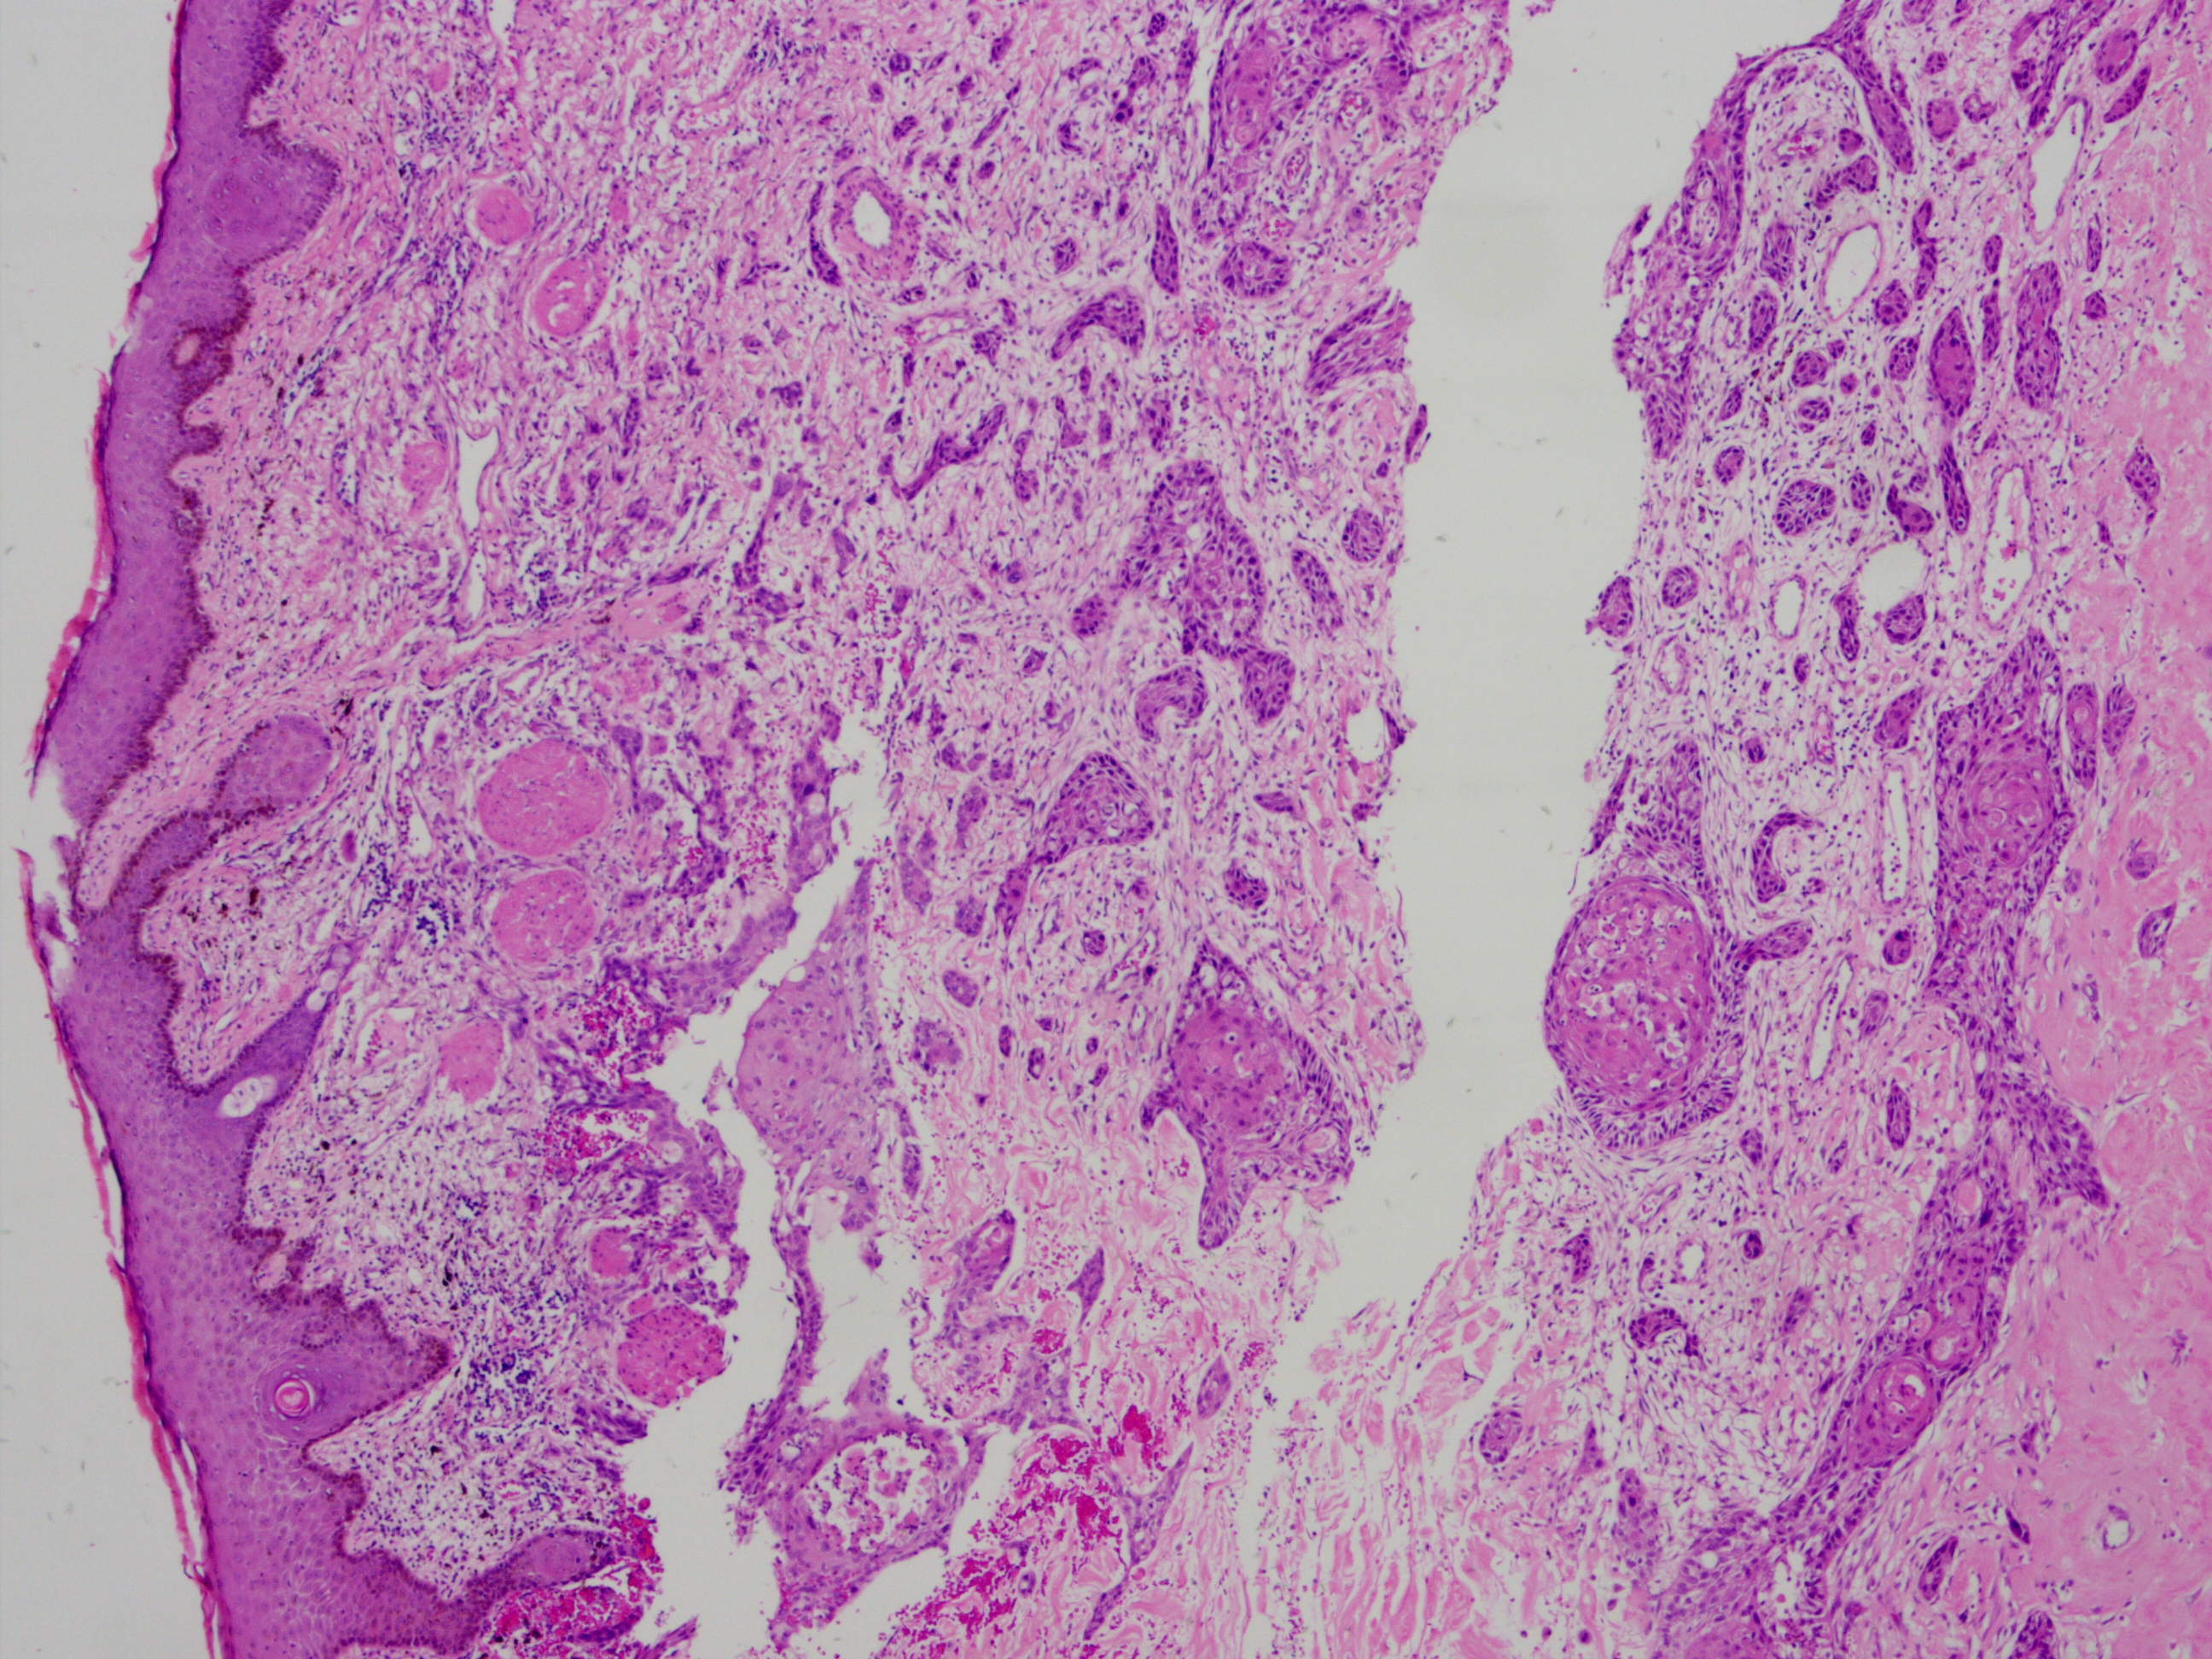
Figure 1. H&E, ×40.
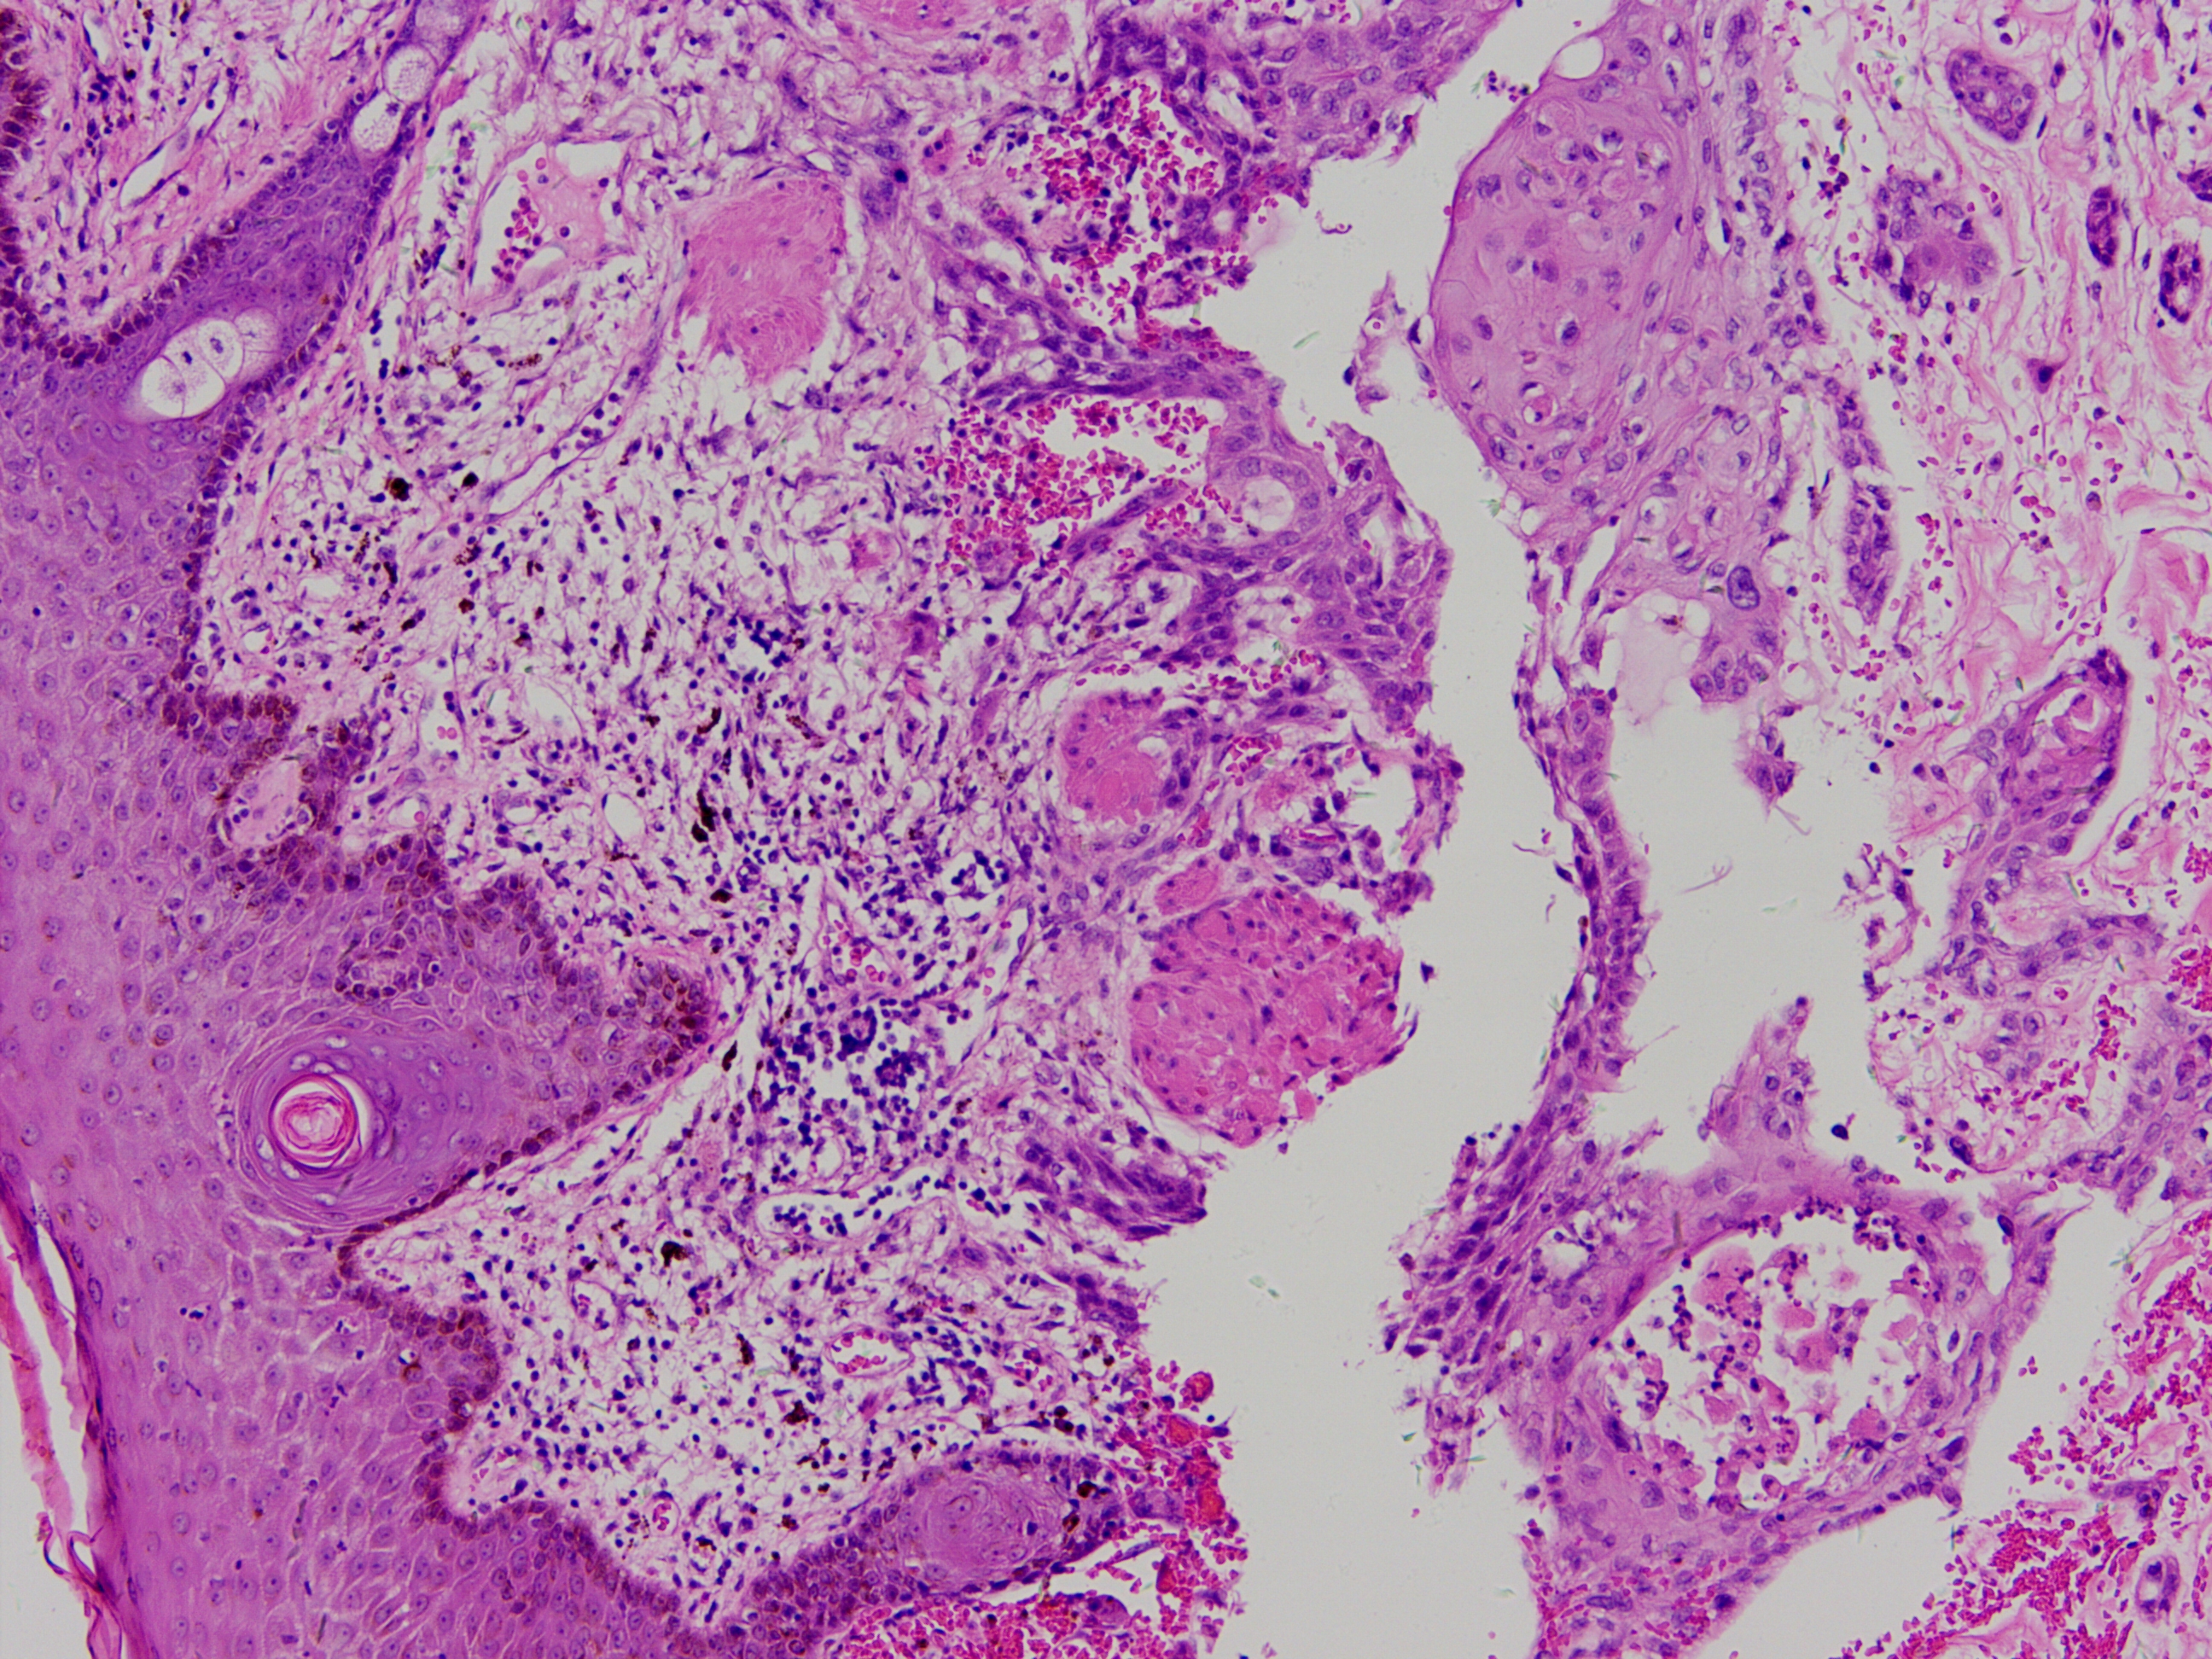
Figure 2. H&E, ×100.
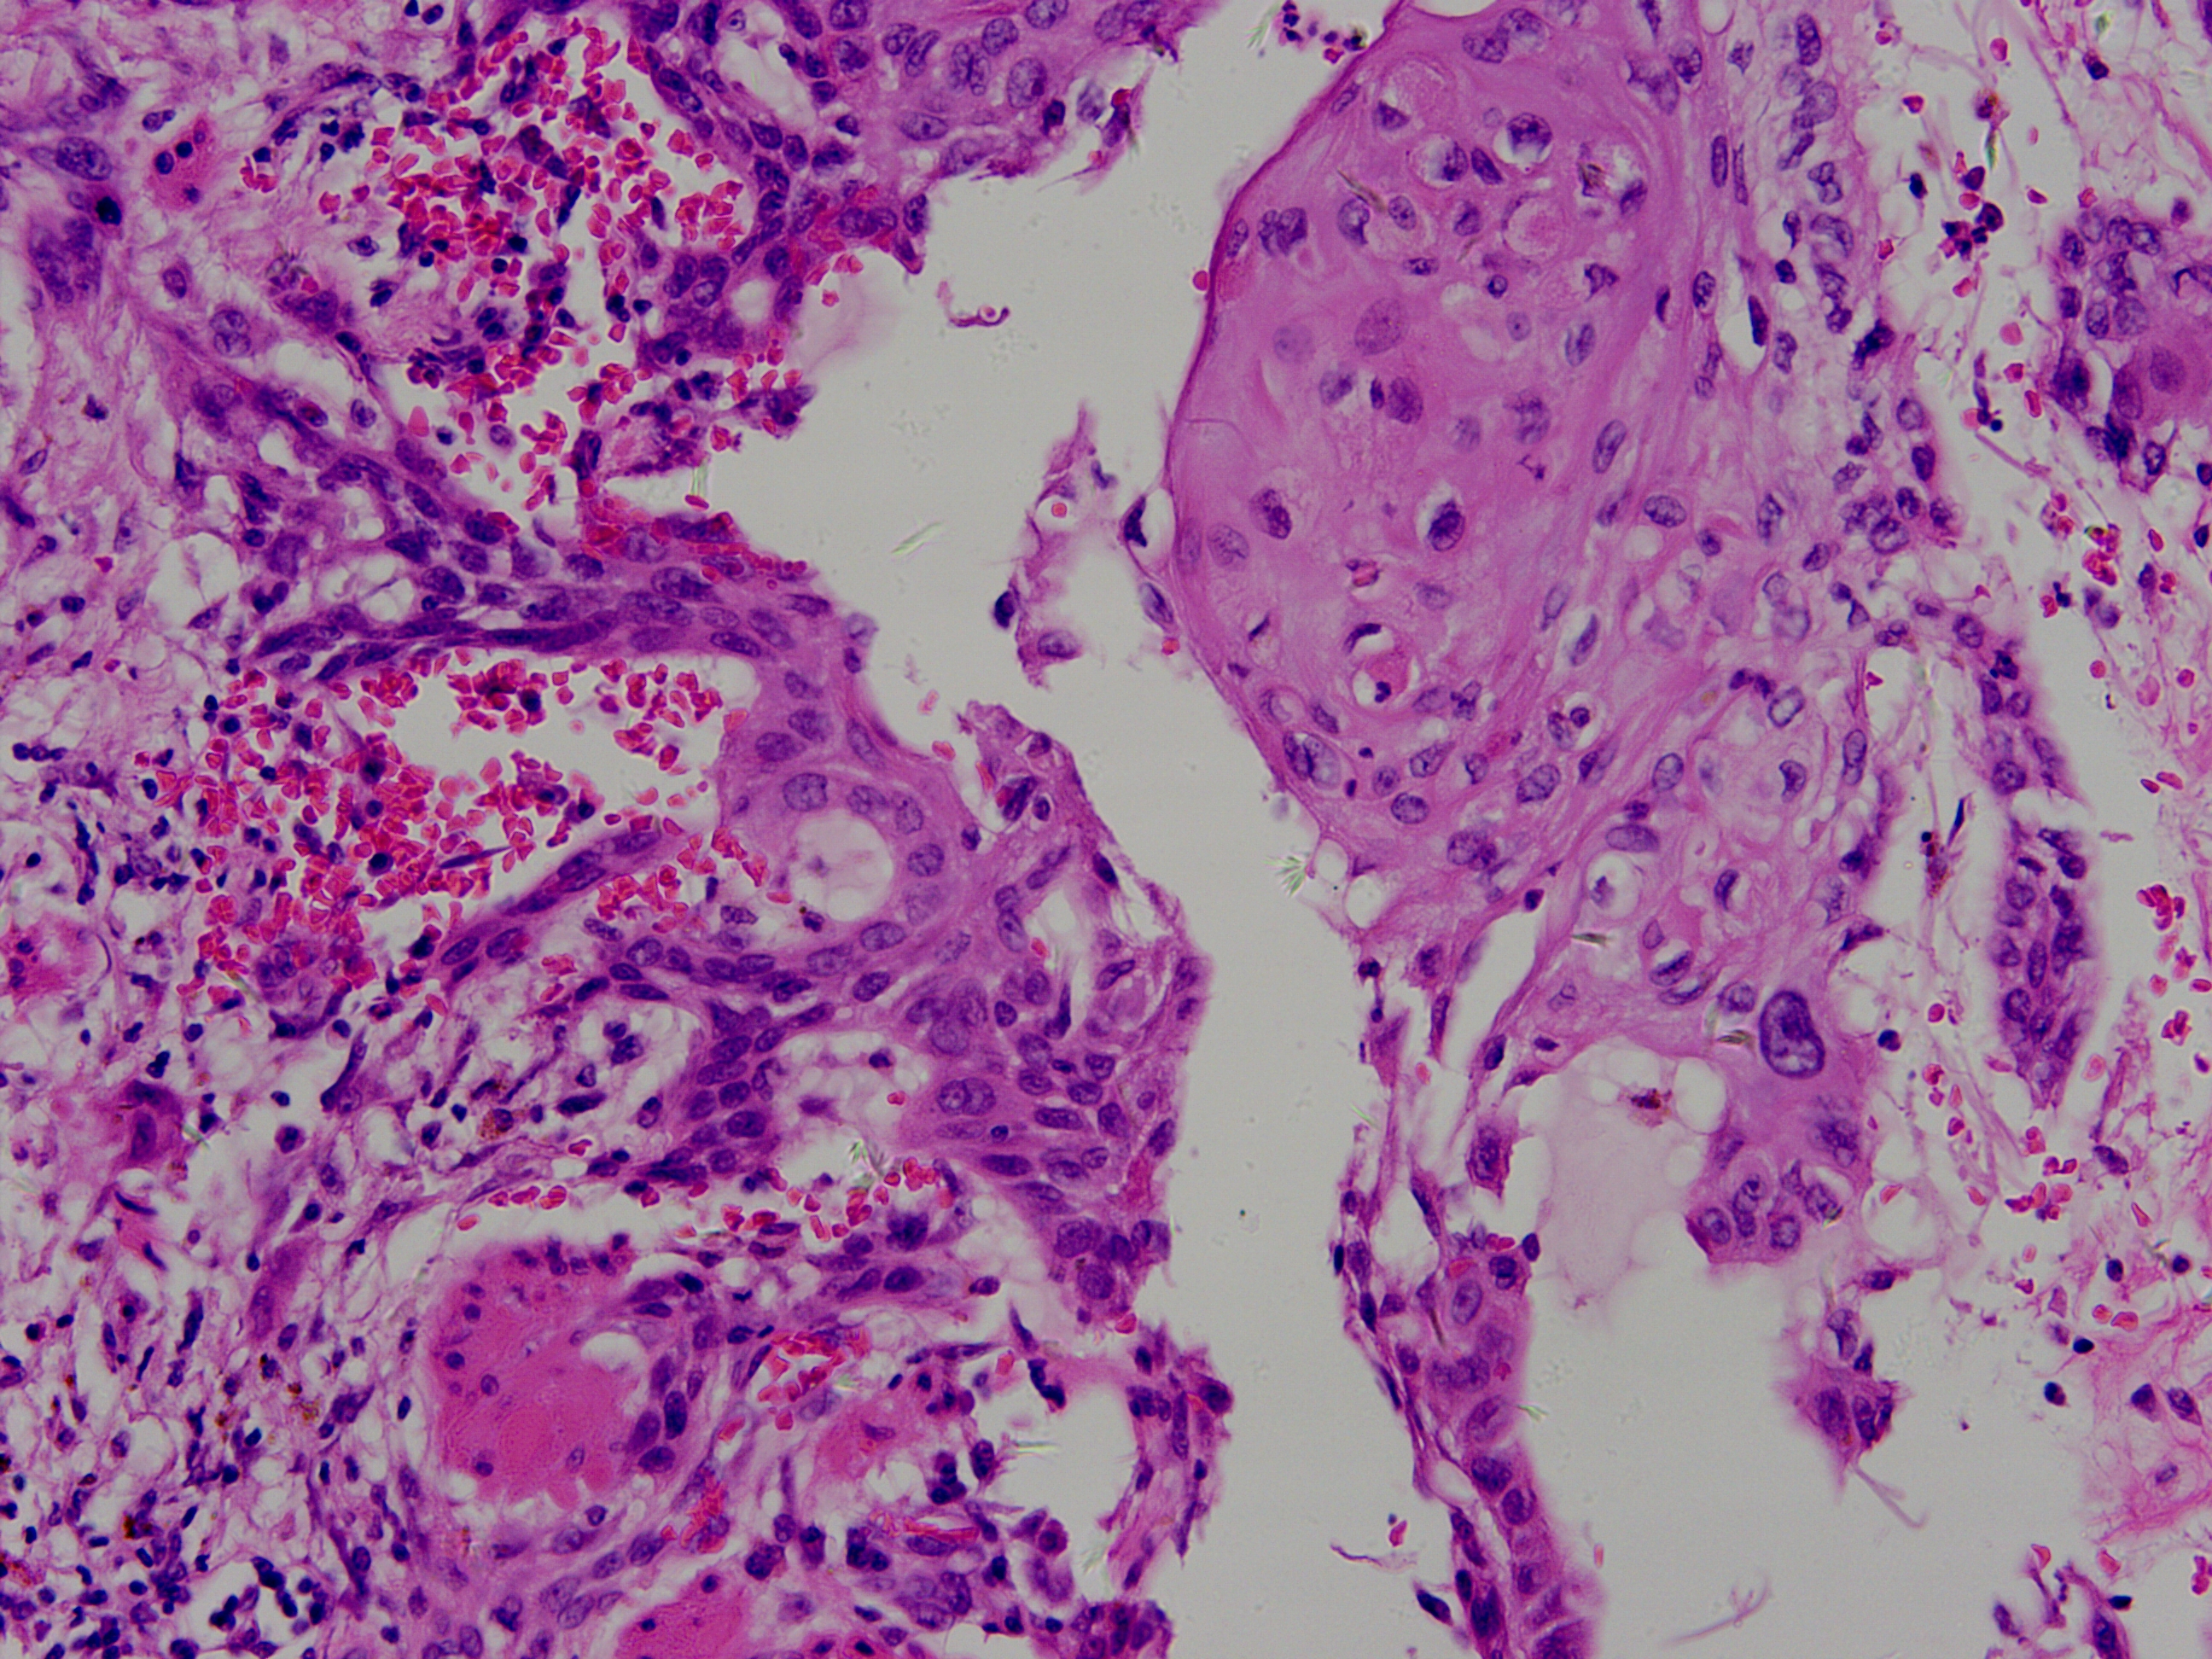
Figure 3. H&E, ×200.
H&E section from the inner cheek showing the lesion.
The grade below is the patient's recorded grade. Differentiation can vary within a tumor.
Diagnosis: oral squamous cell carcinoma
Tumor differentiation: moderately differentiated